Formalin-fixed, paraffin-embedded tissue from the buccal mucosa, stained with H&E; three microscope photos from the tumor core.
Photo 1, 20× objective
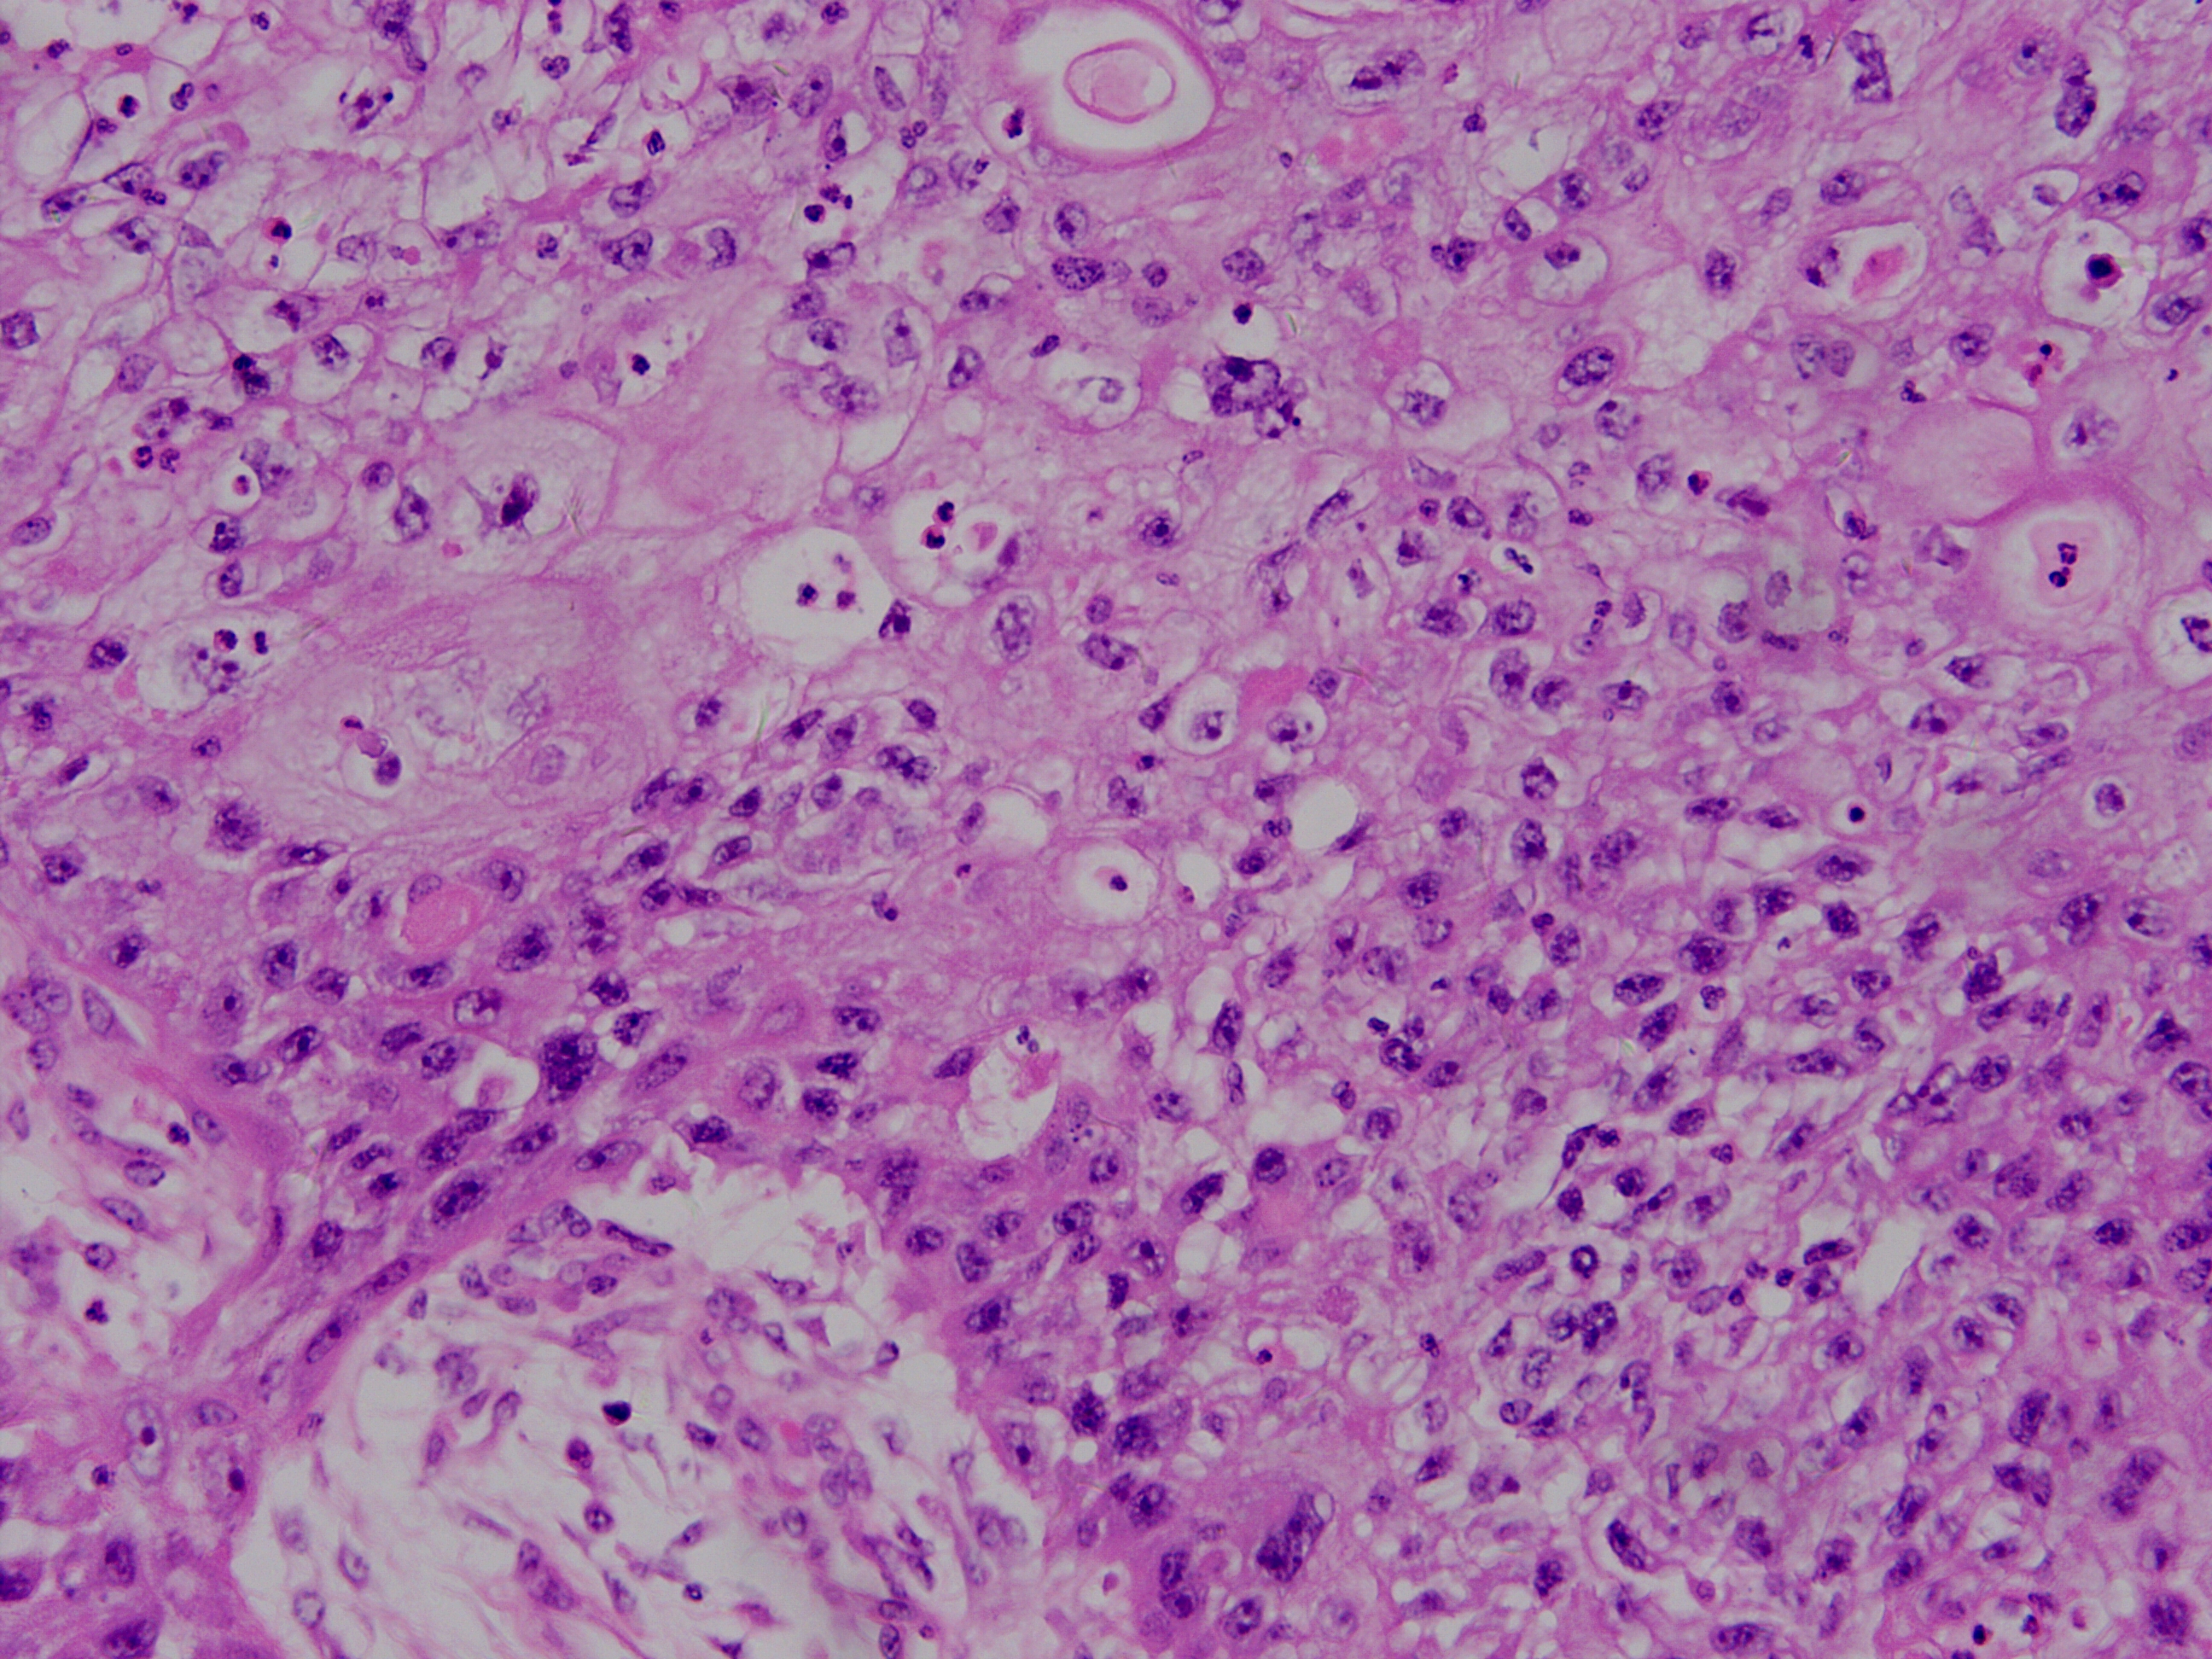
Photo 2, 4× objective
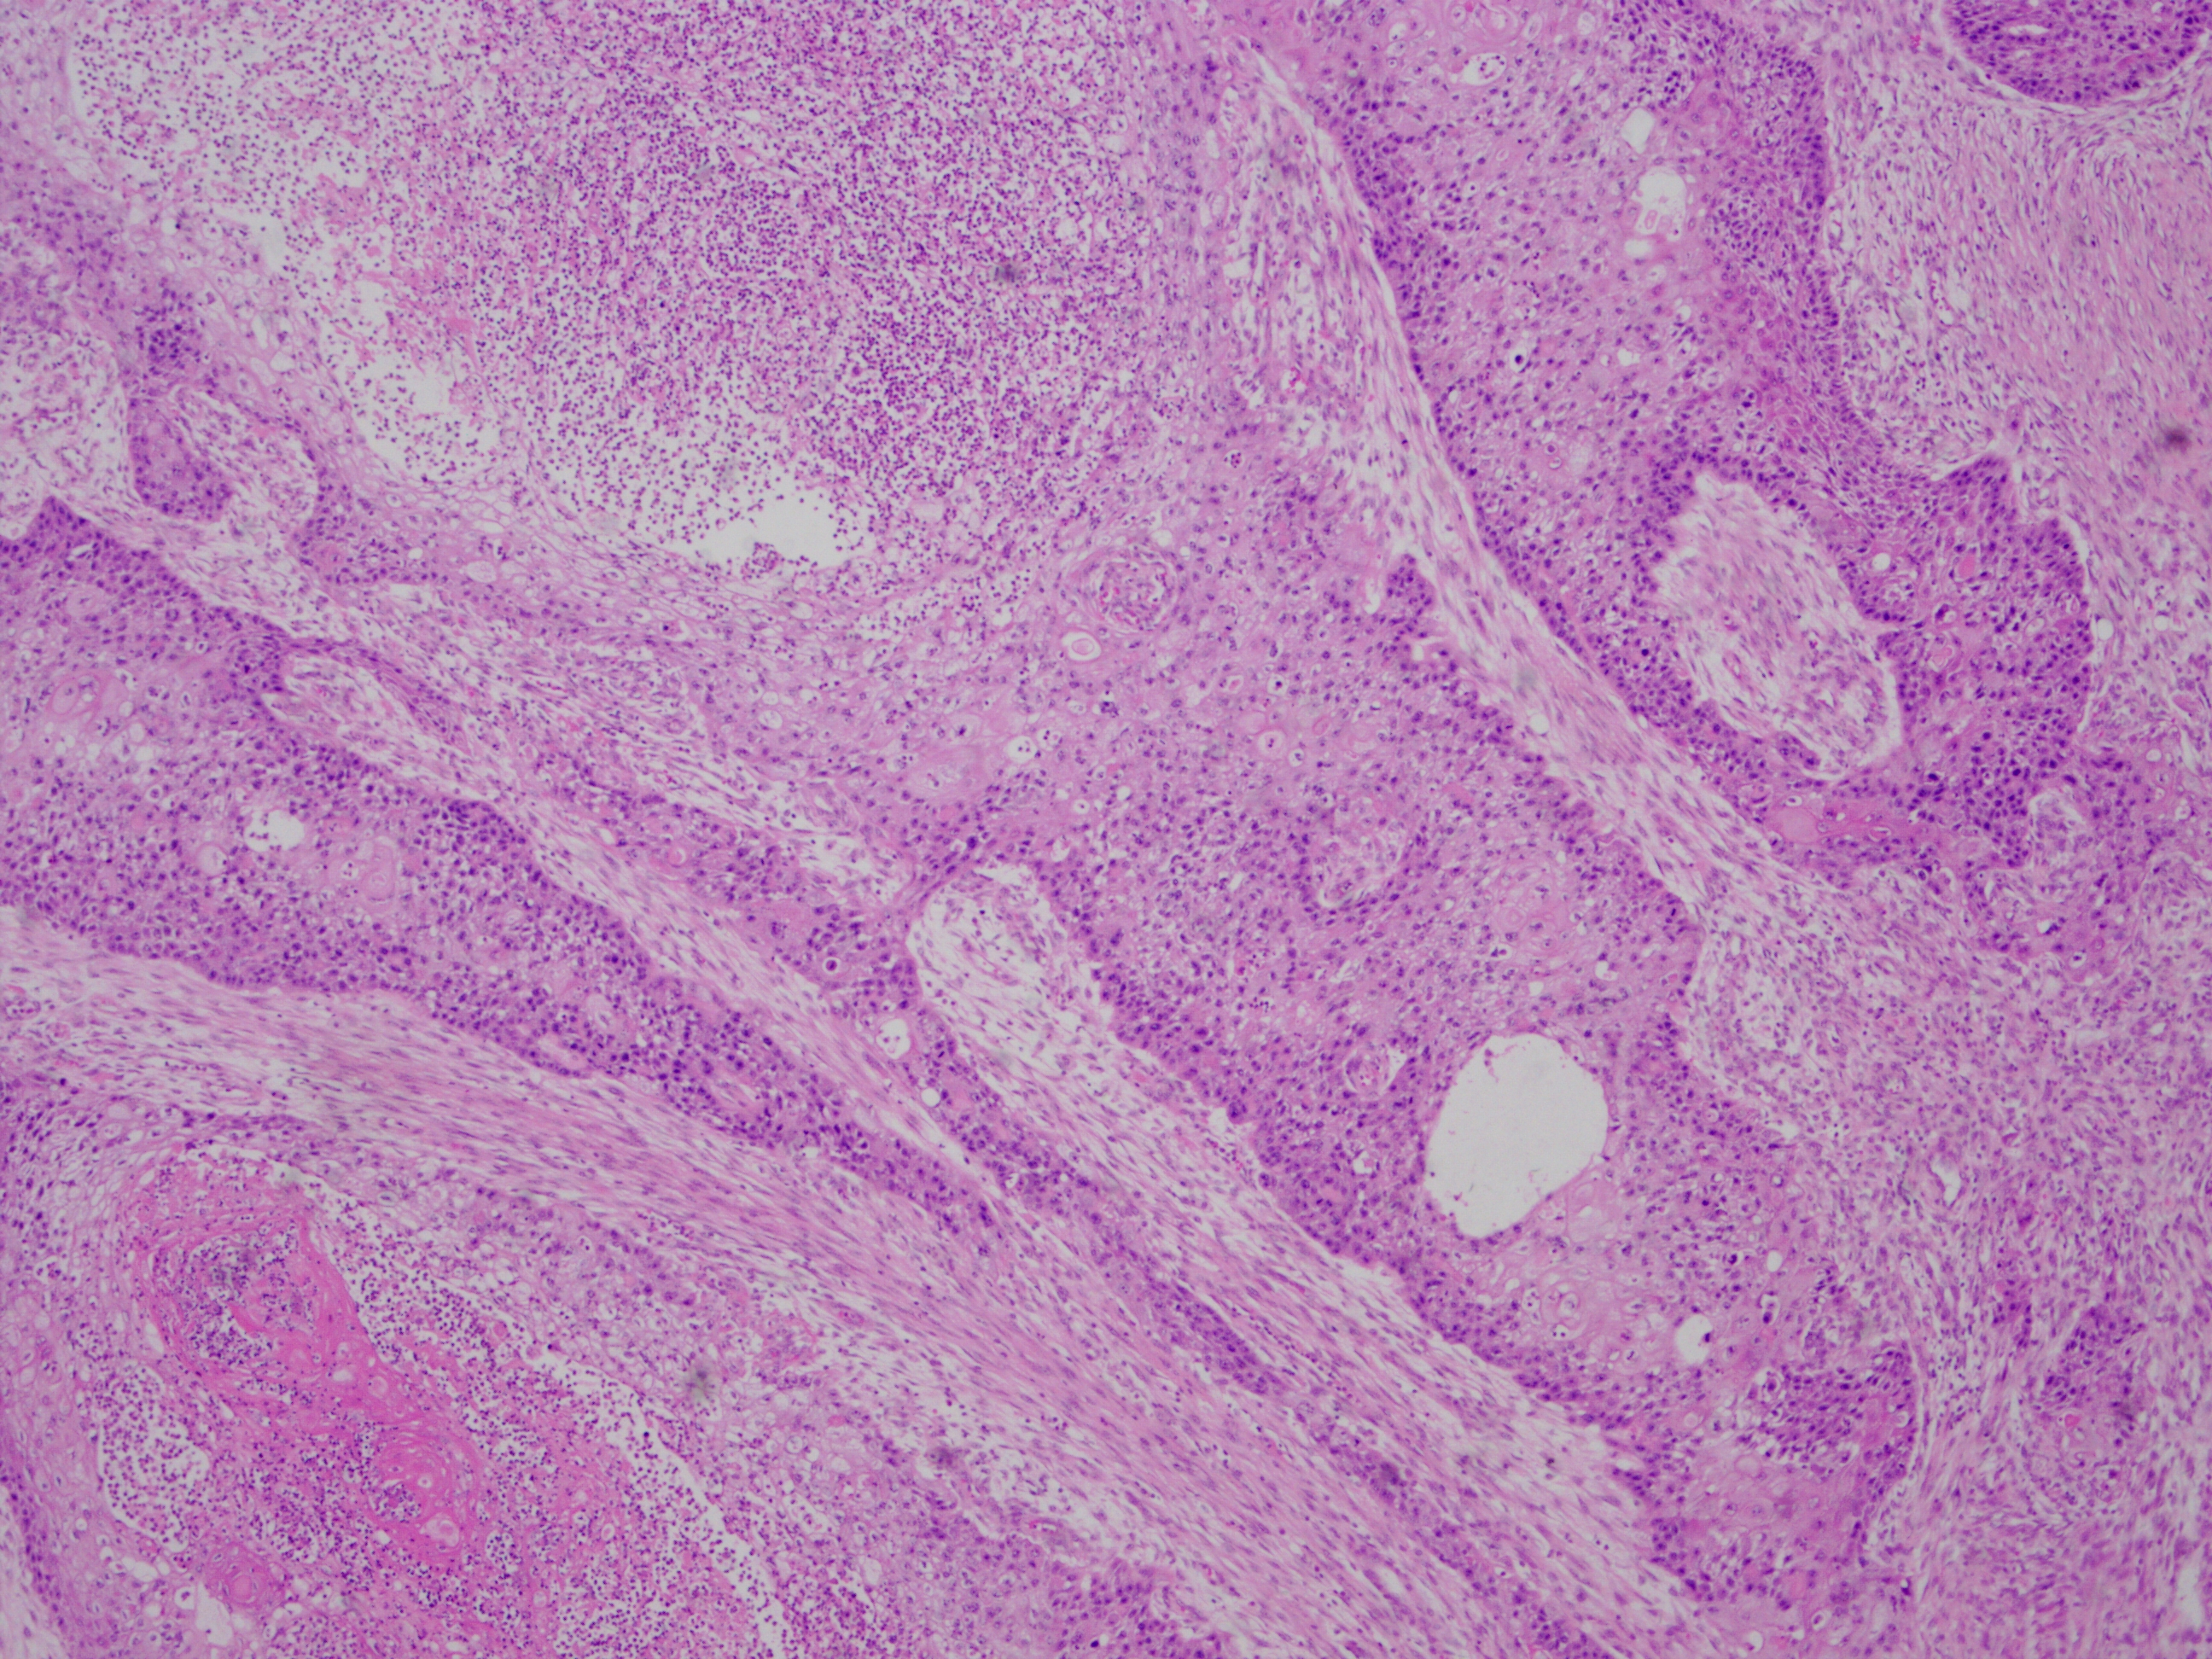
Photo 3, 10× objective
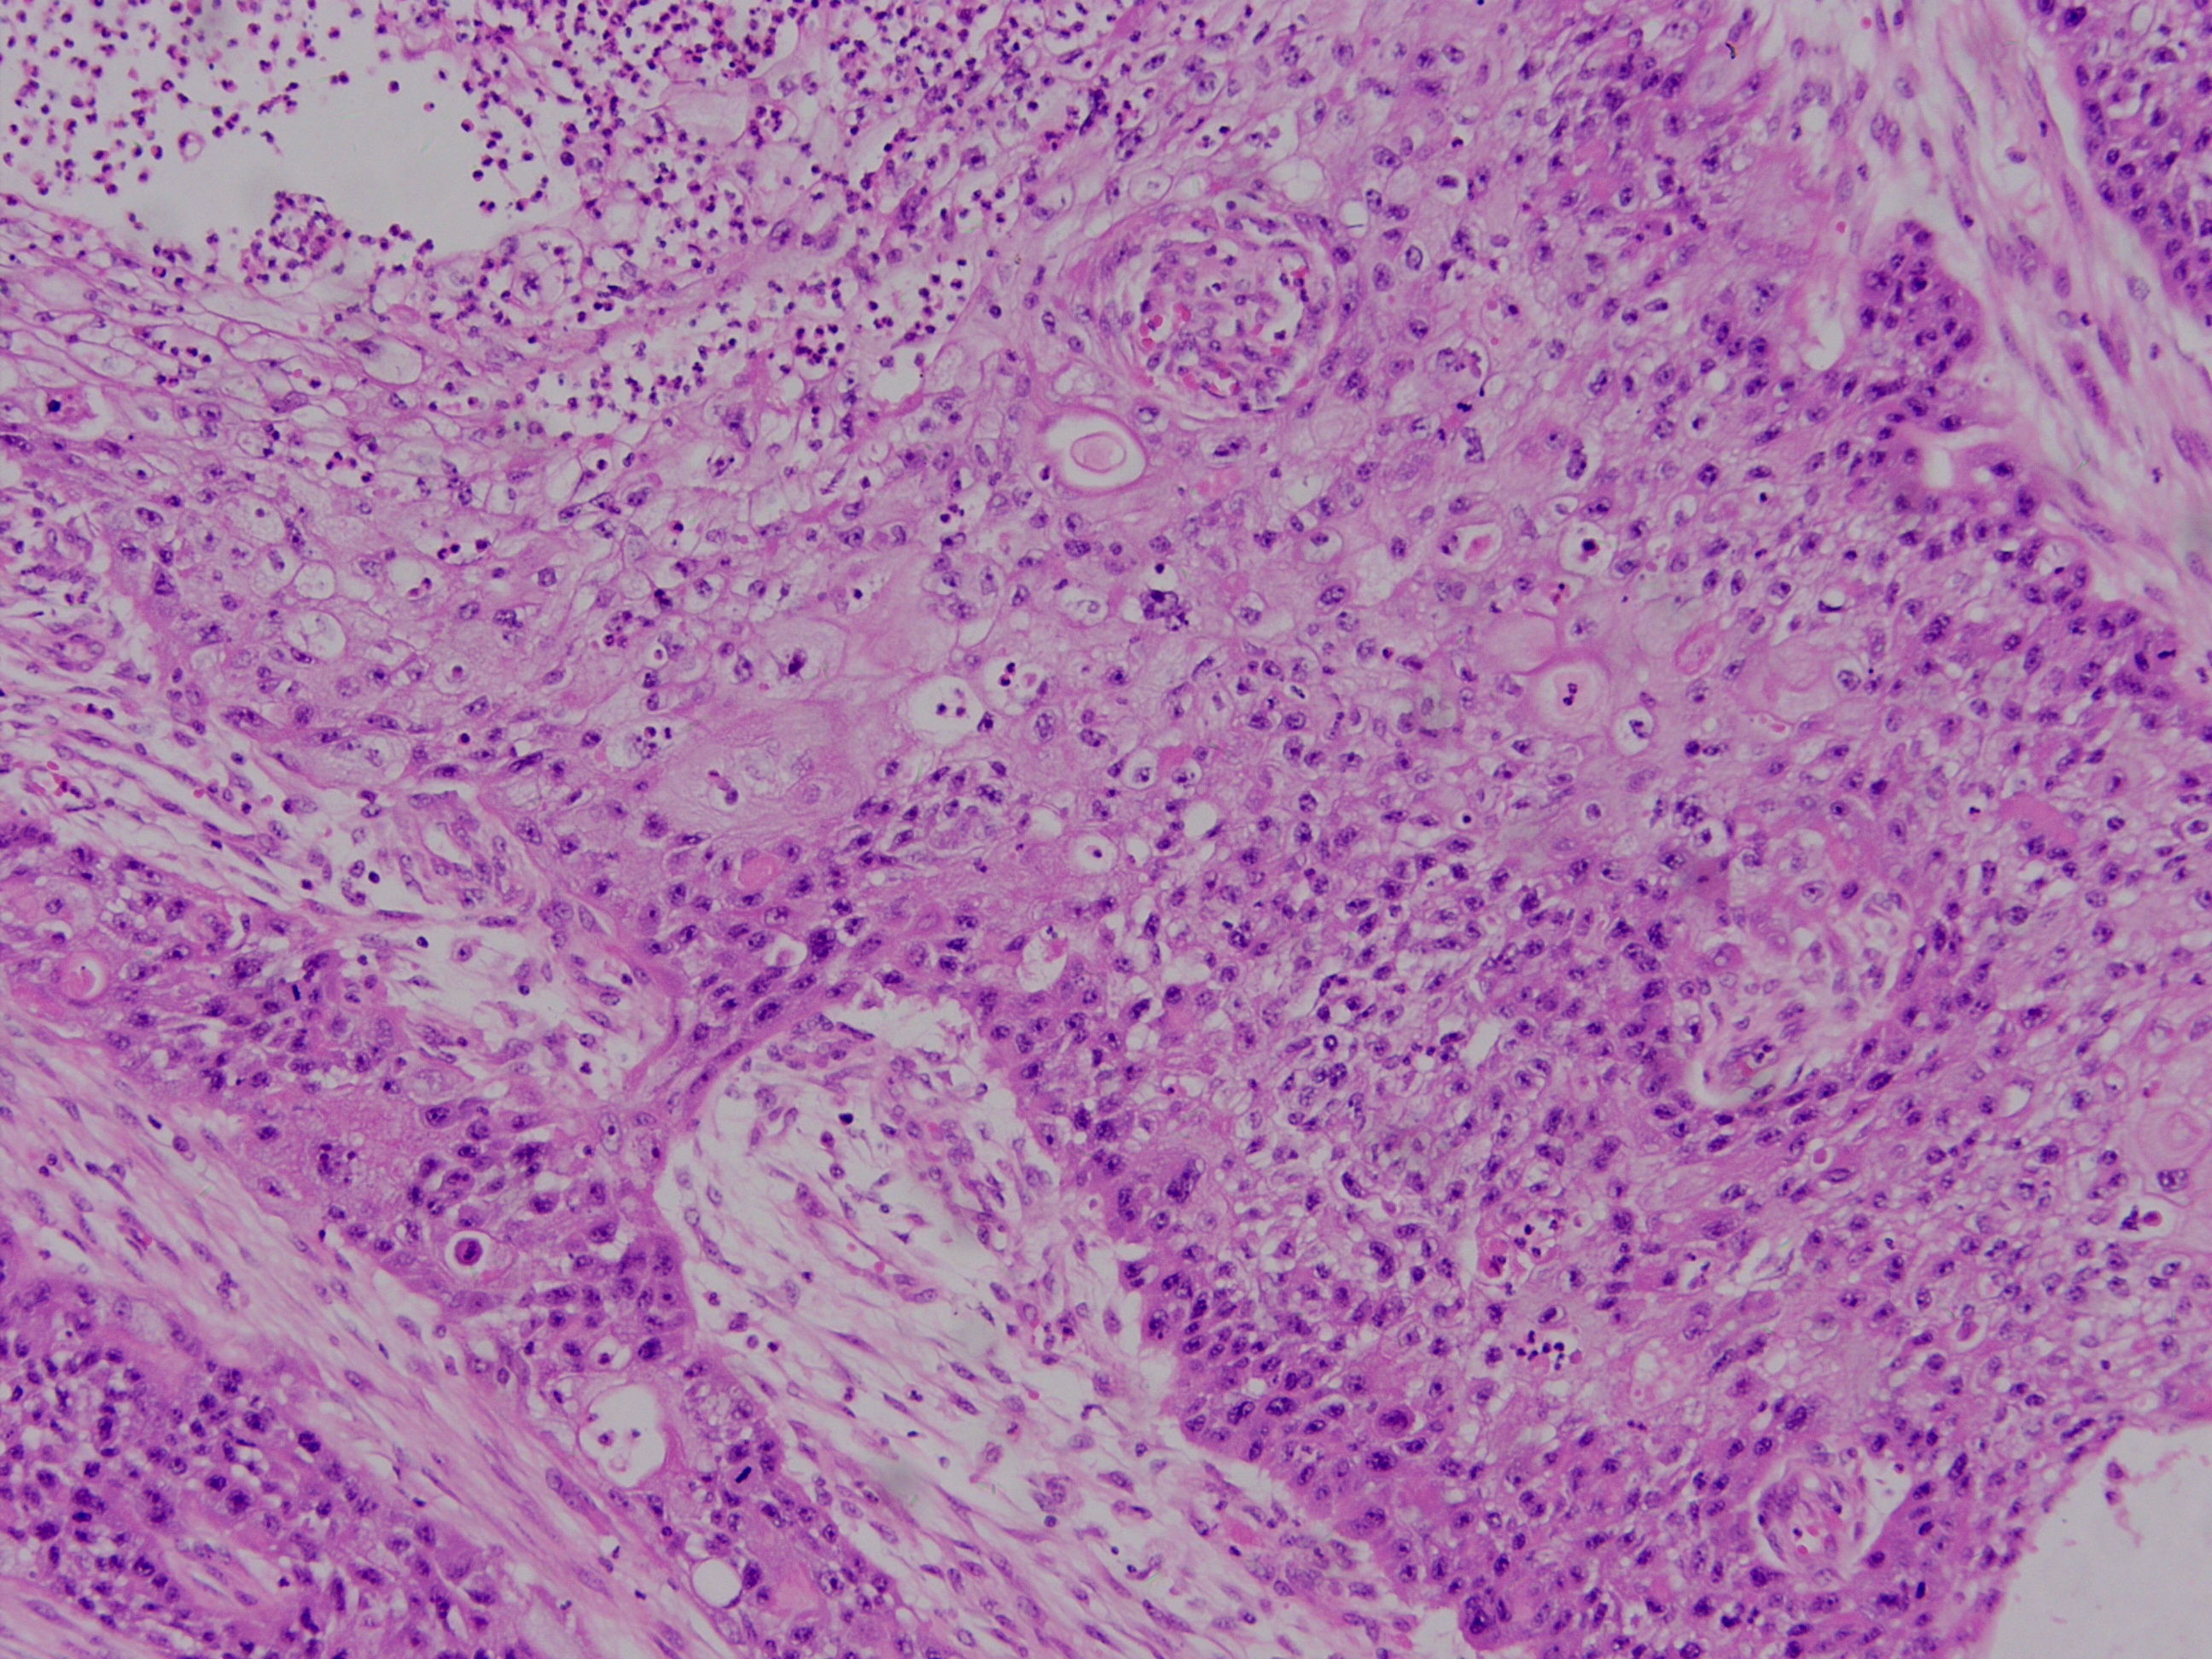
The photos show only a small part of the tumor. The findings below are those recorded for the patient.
Diagnosis: oral squamous cell carcinoma
Differentiation: moderately differentiated
Perineural invasion: not noted
Vascular invasion: not noted
Regional lymph node metastasis: not noted
Surgical margin: clear of tumor